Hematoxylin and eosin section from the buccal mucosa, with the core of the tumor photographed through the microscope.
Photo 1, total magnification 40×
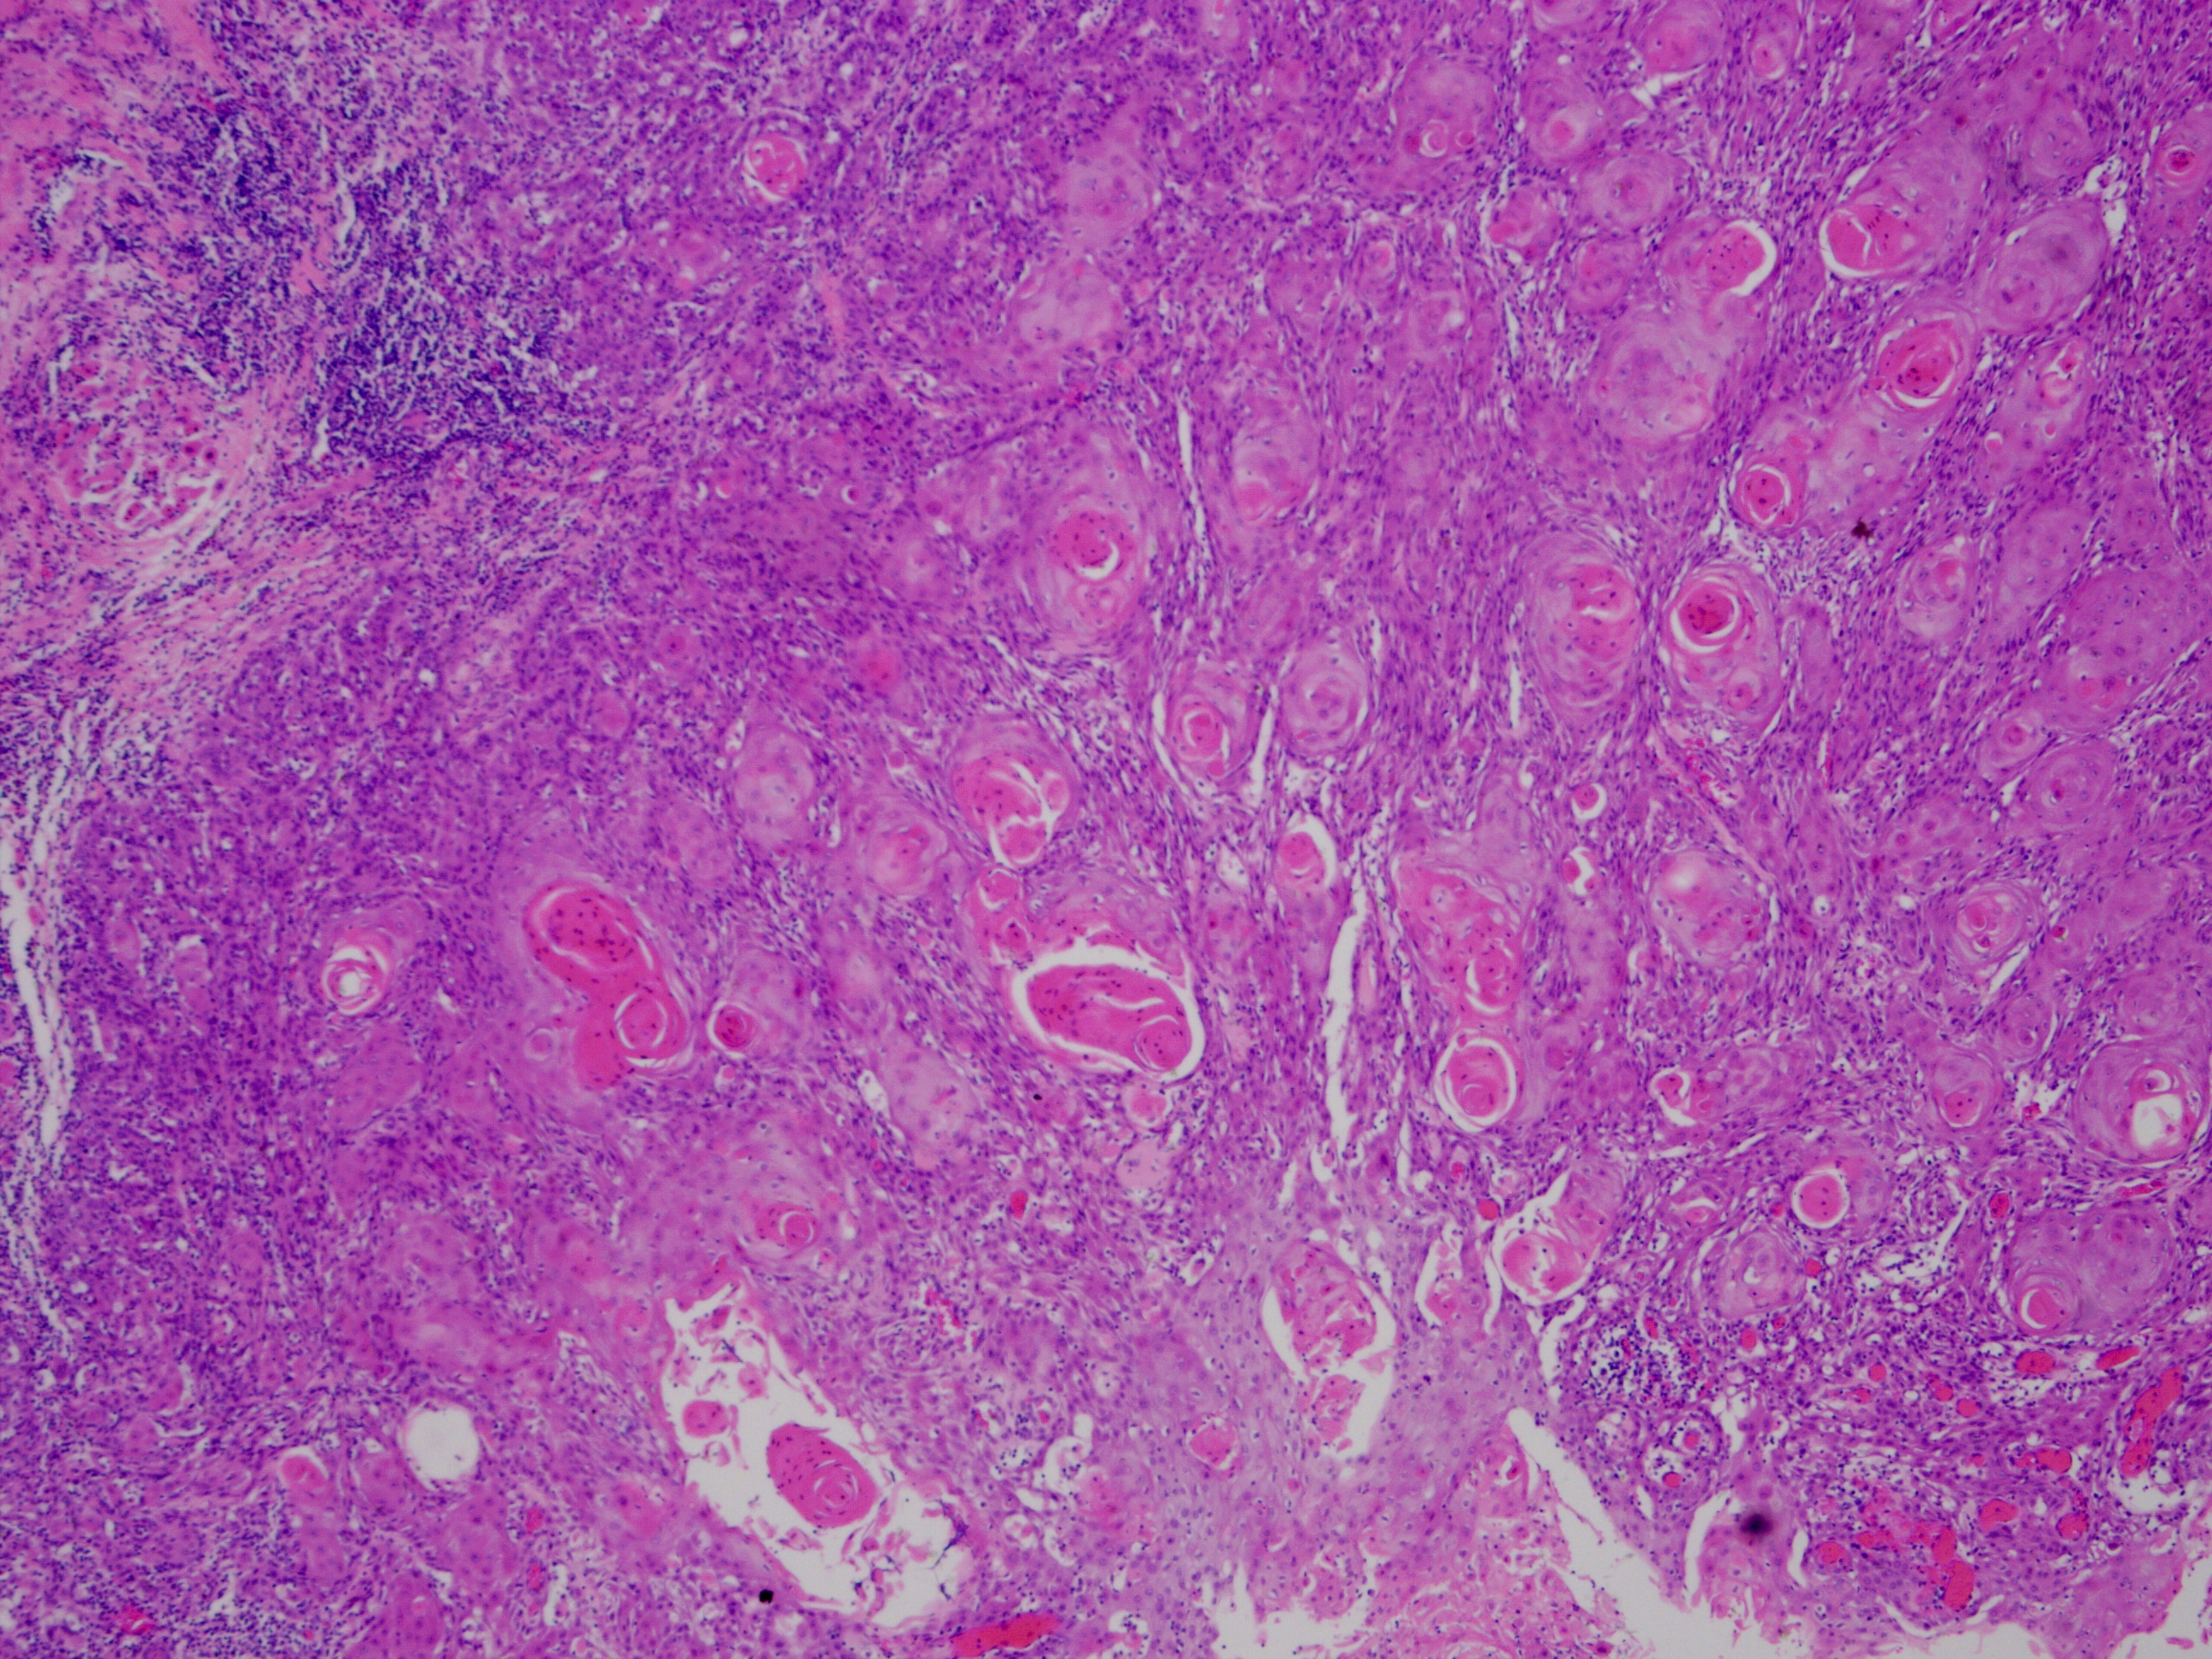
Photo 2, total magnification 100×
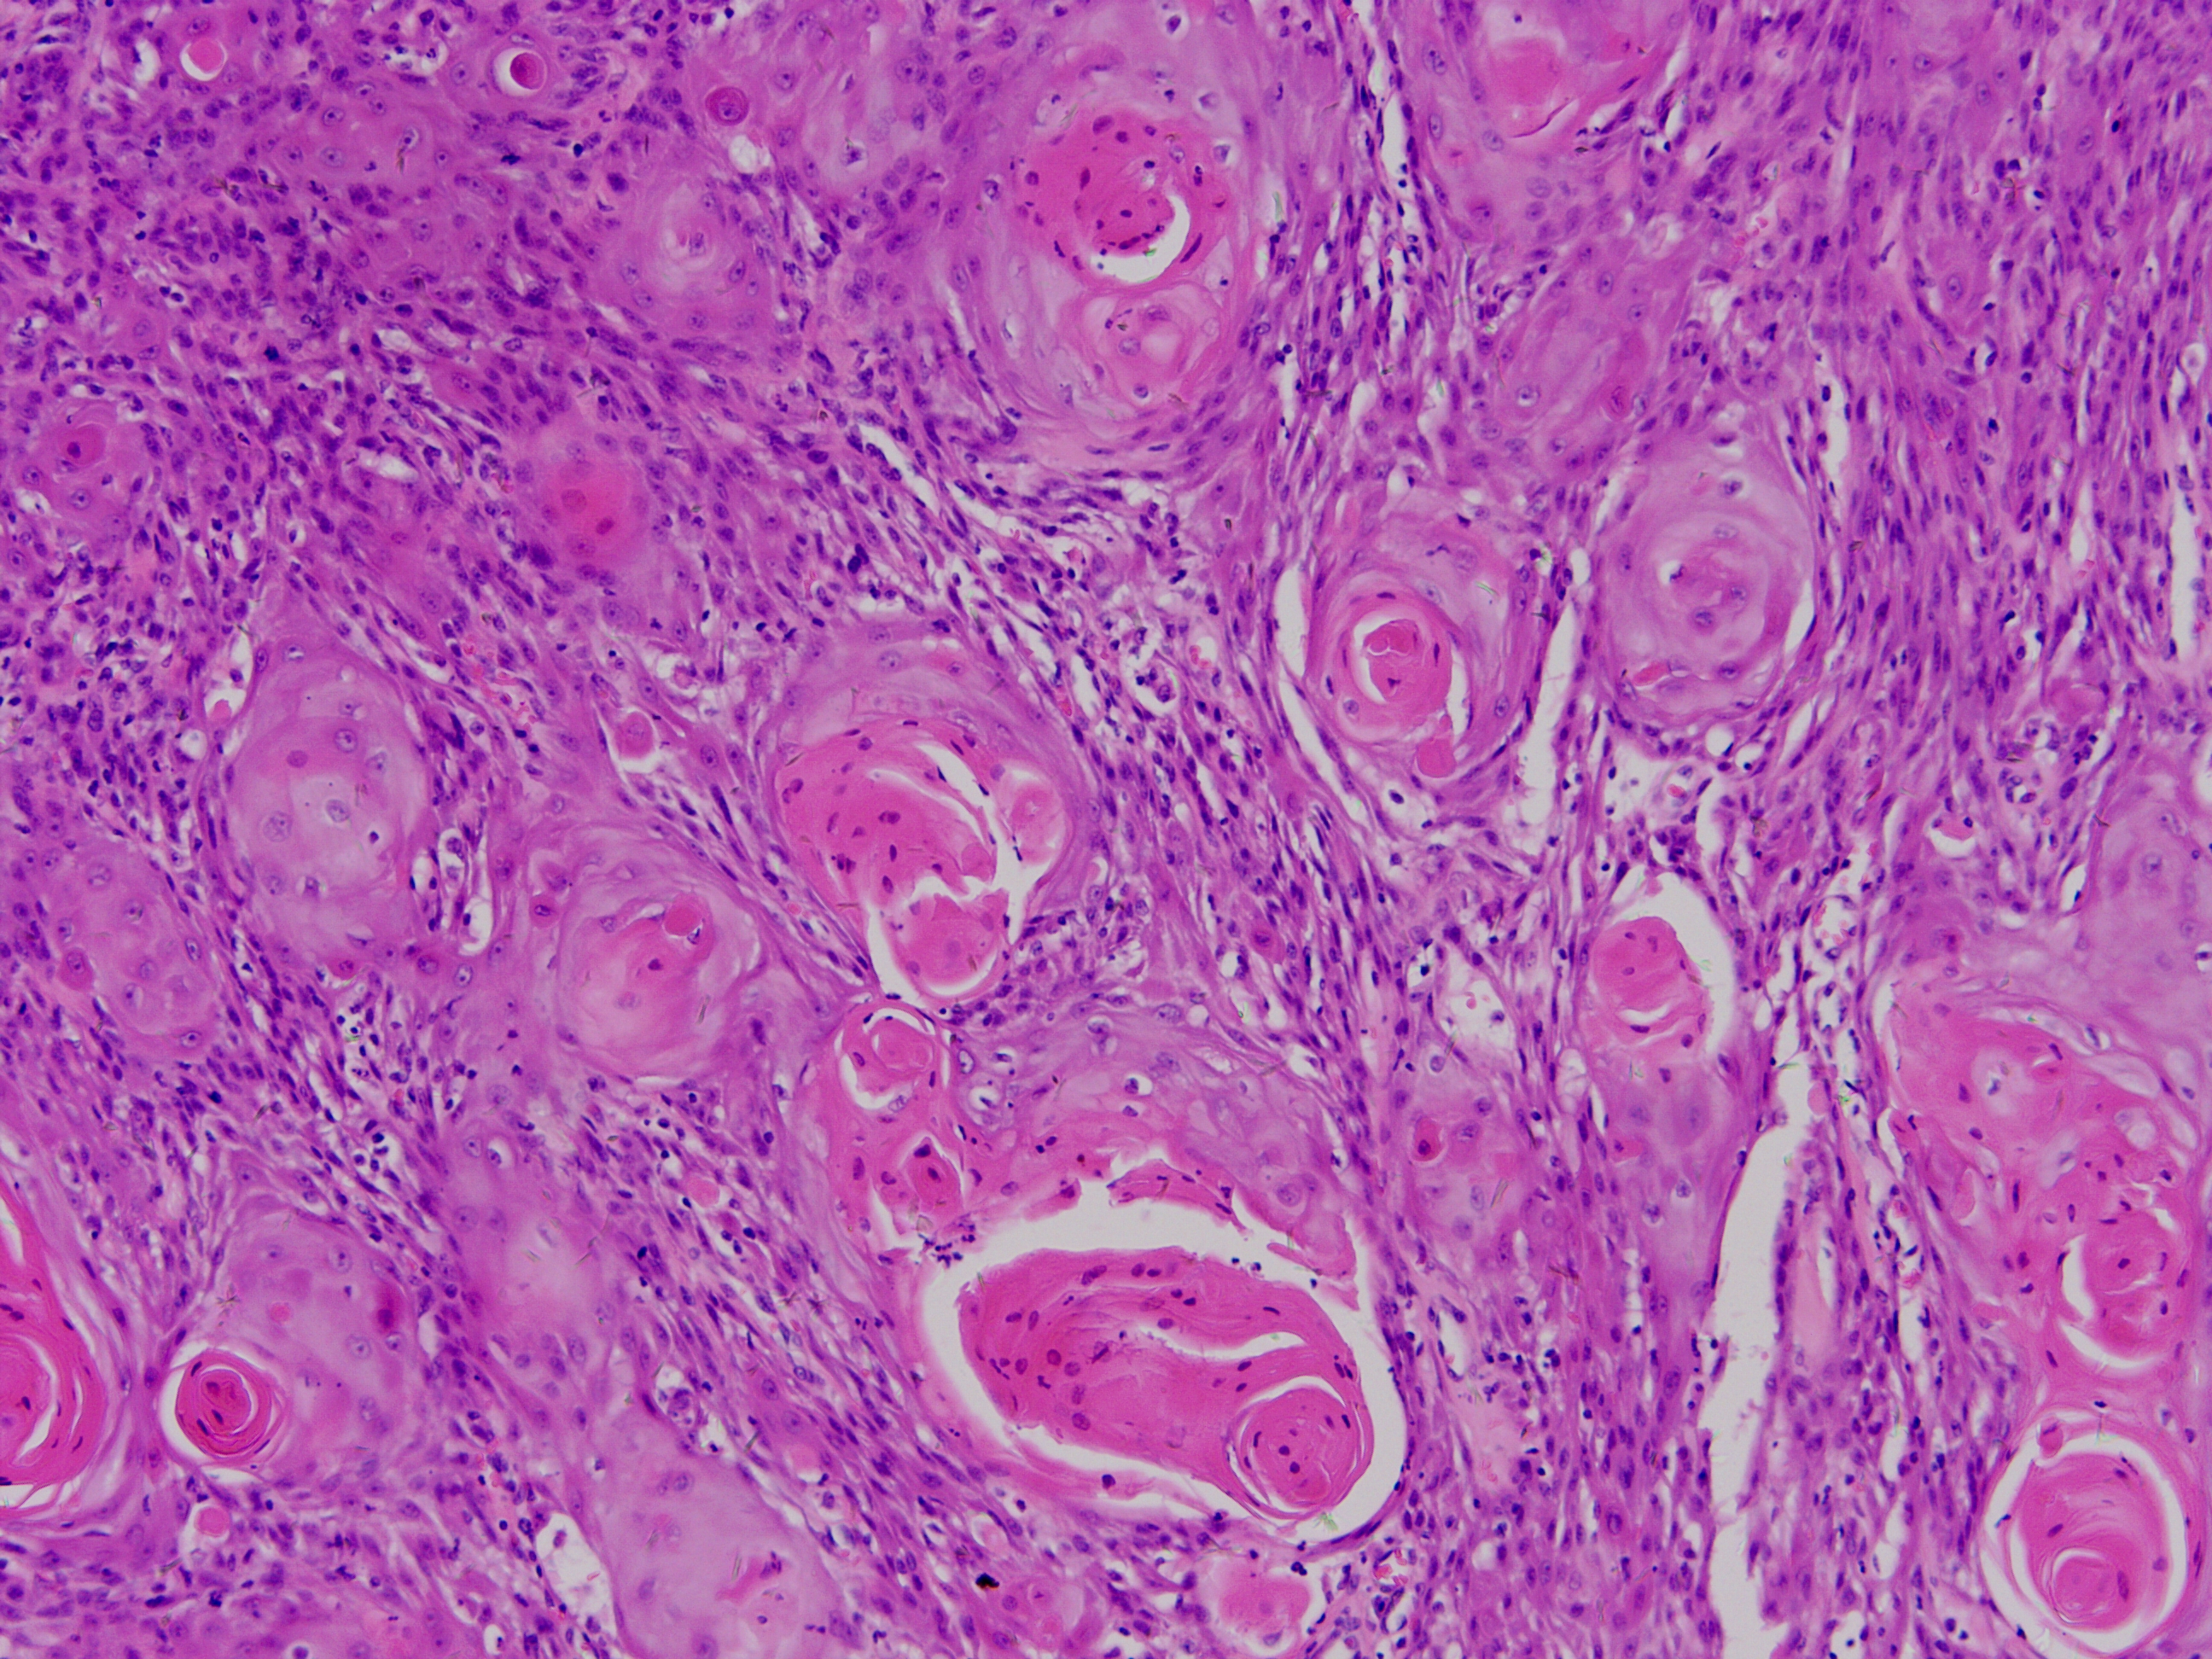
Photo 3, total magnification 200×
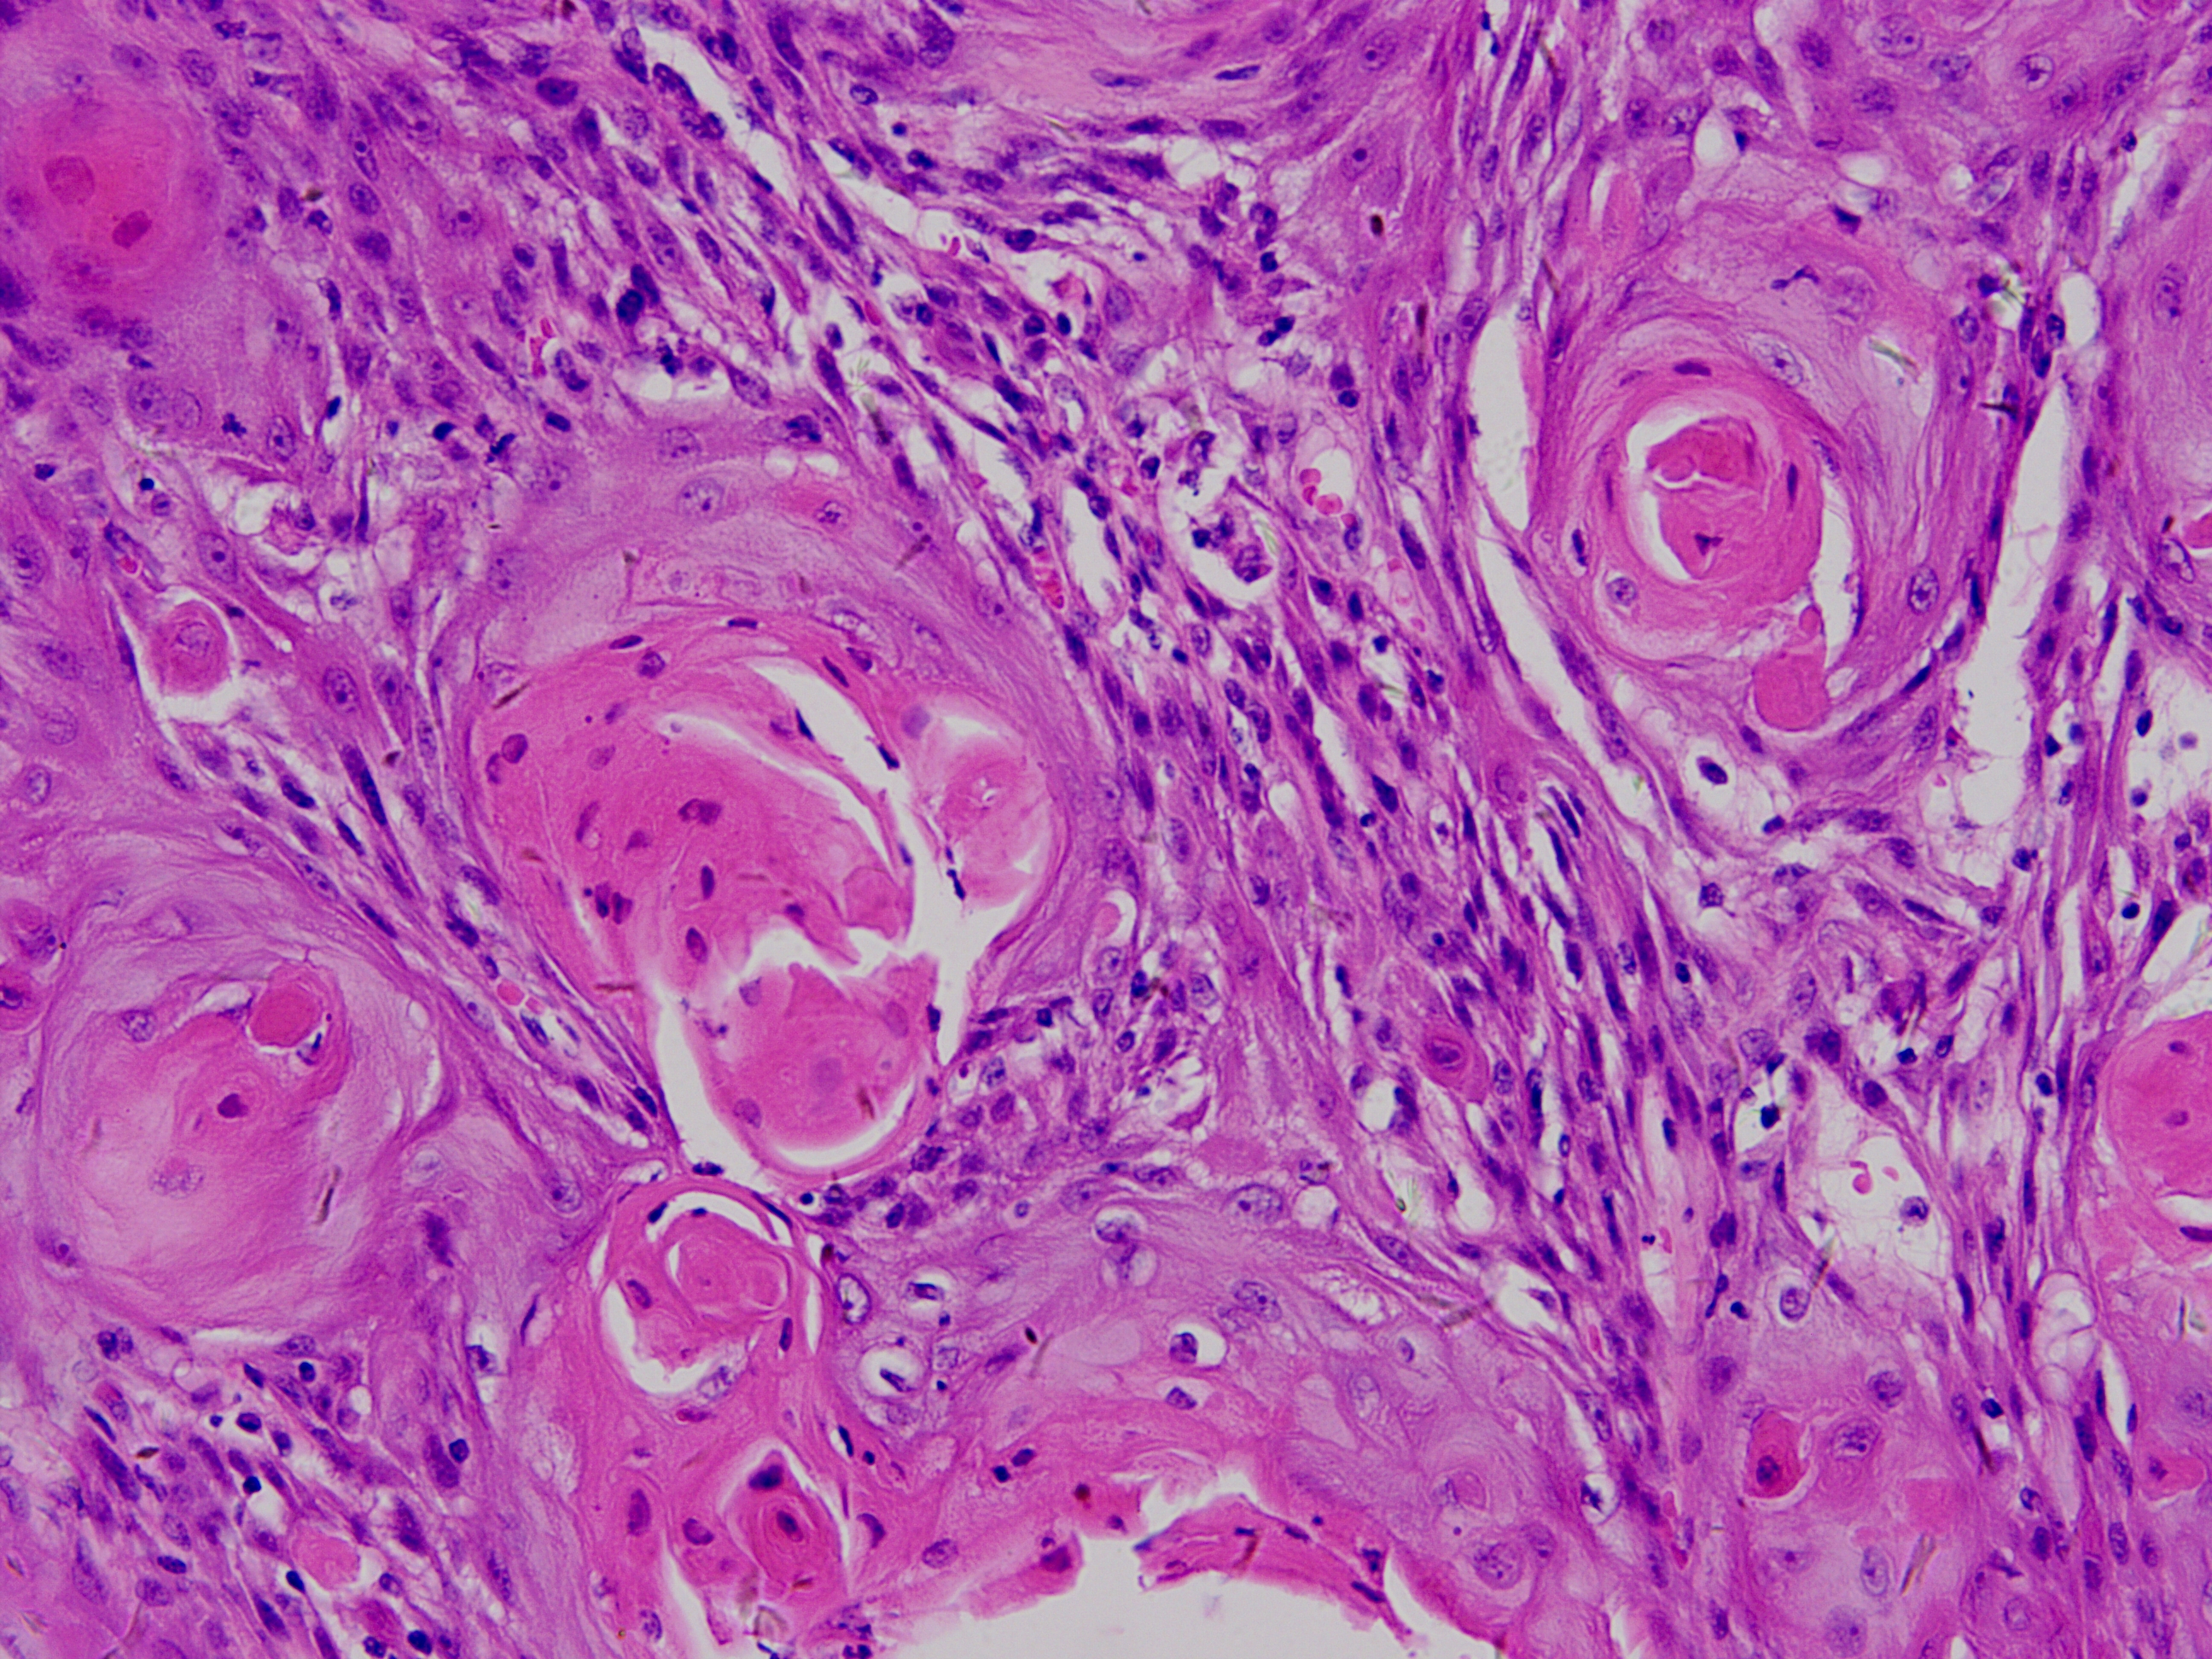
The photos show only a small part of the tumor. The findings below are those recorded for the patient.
{
  "diagnosis": "squamous cell carcinoma",
  "differentiation": "well differentiated",
  "recorded_in_chart": {
    "perineural_invasion": false,
    "vascular_invasion": false,
    "lymph_node_metastasis": true,
    "resection_margin": "clear of tumor"
  }
}